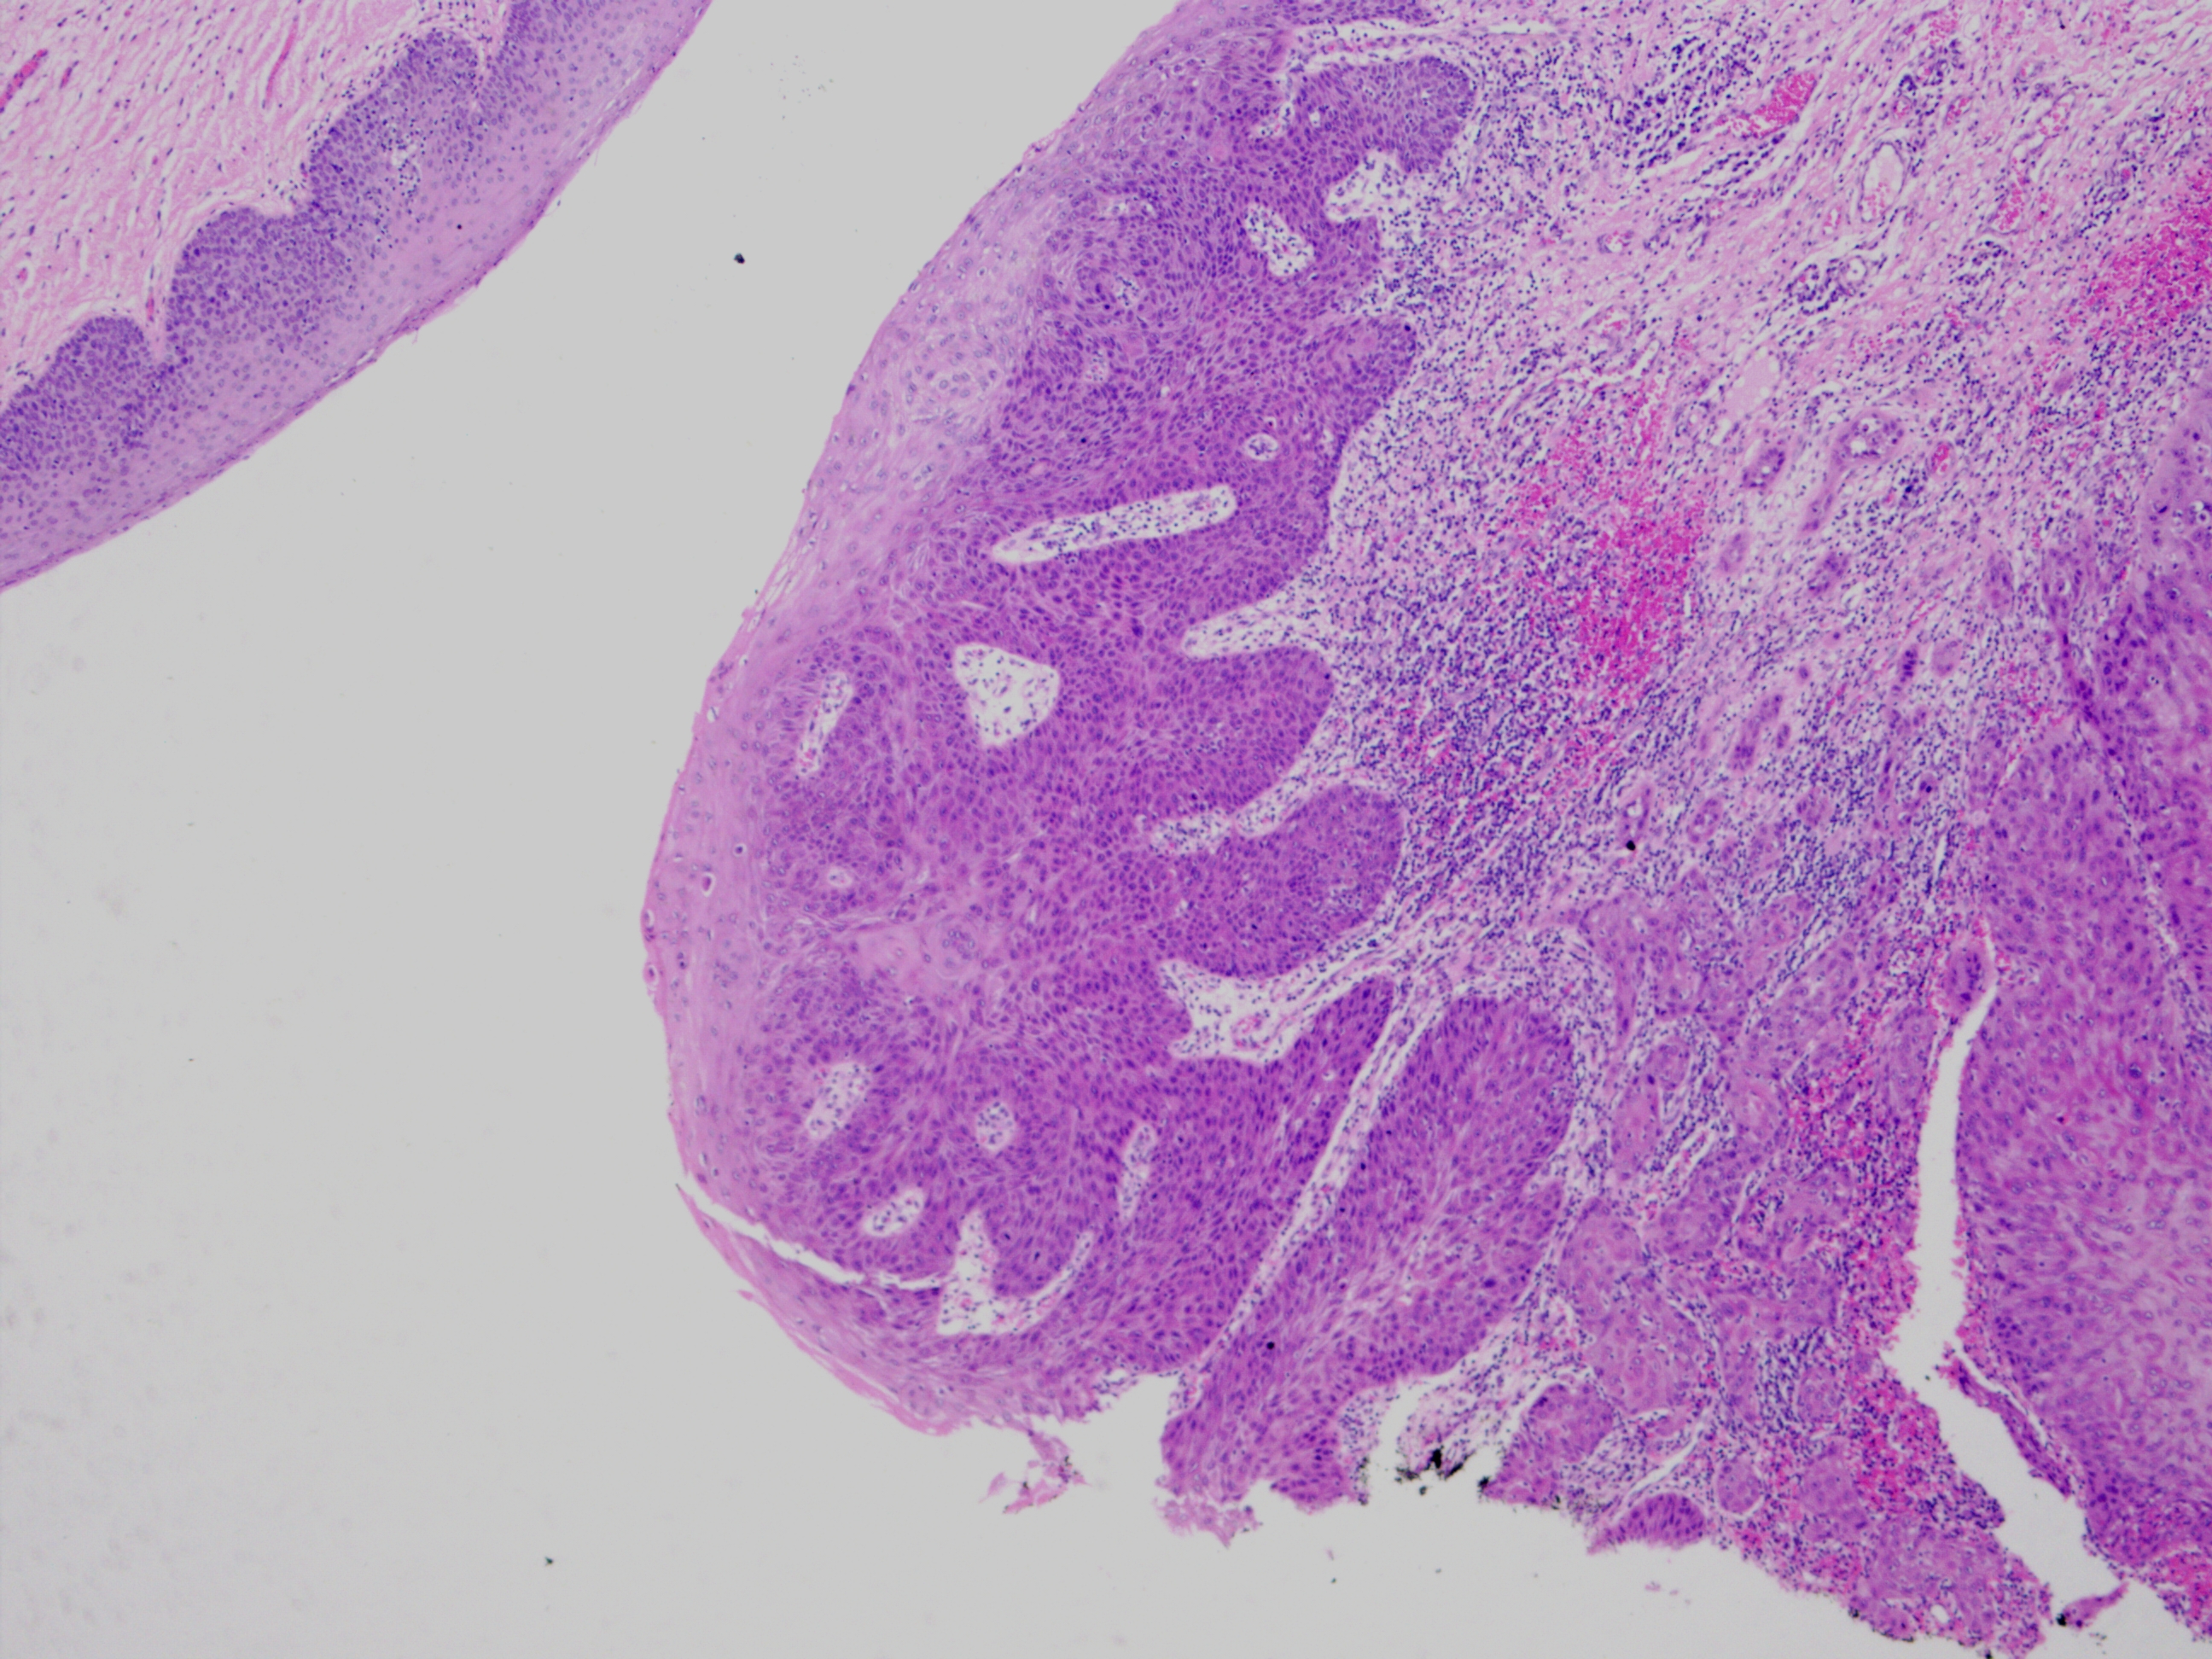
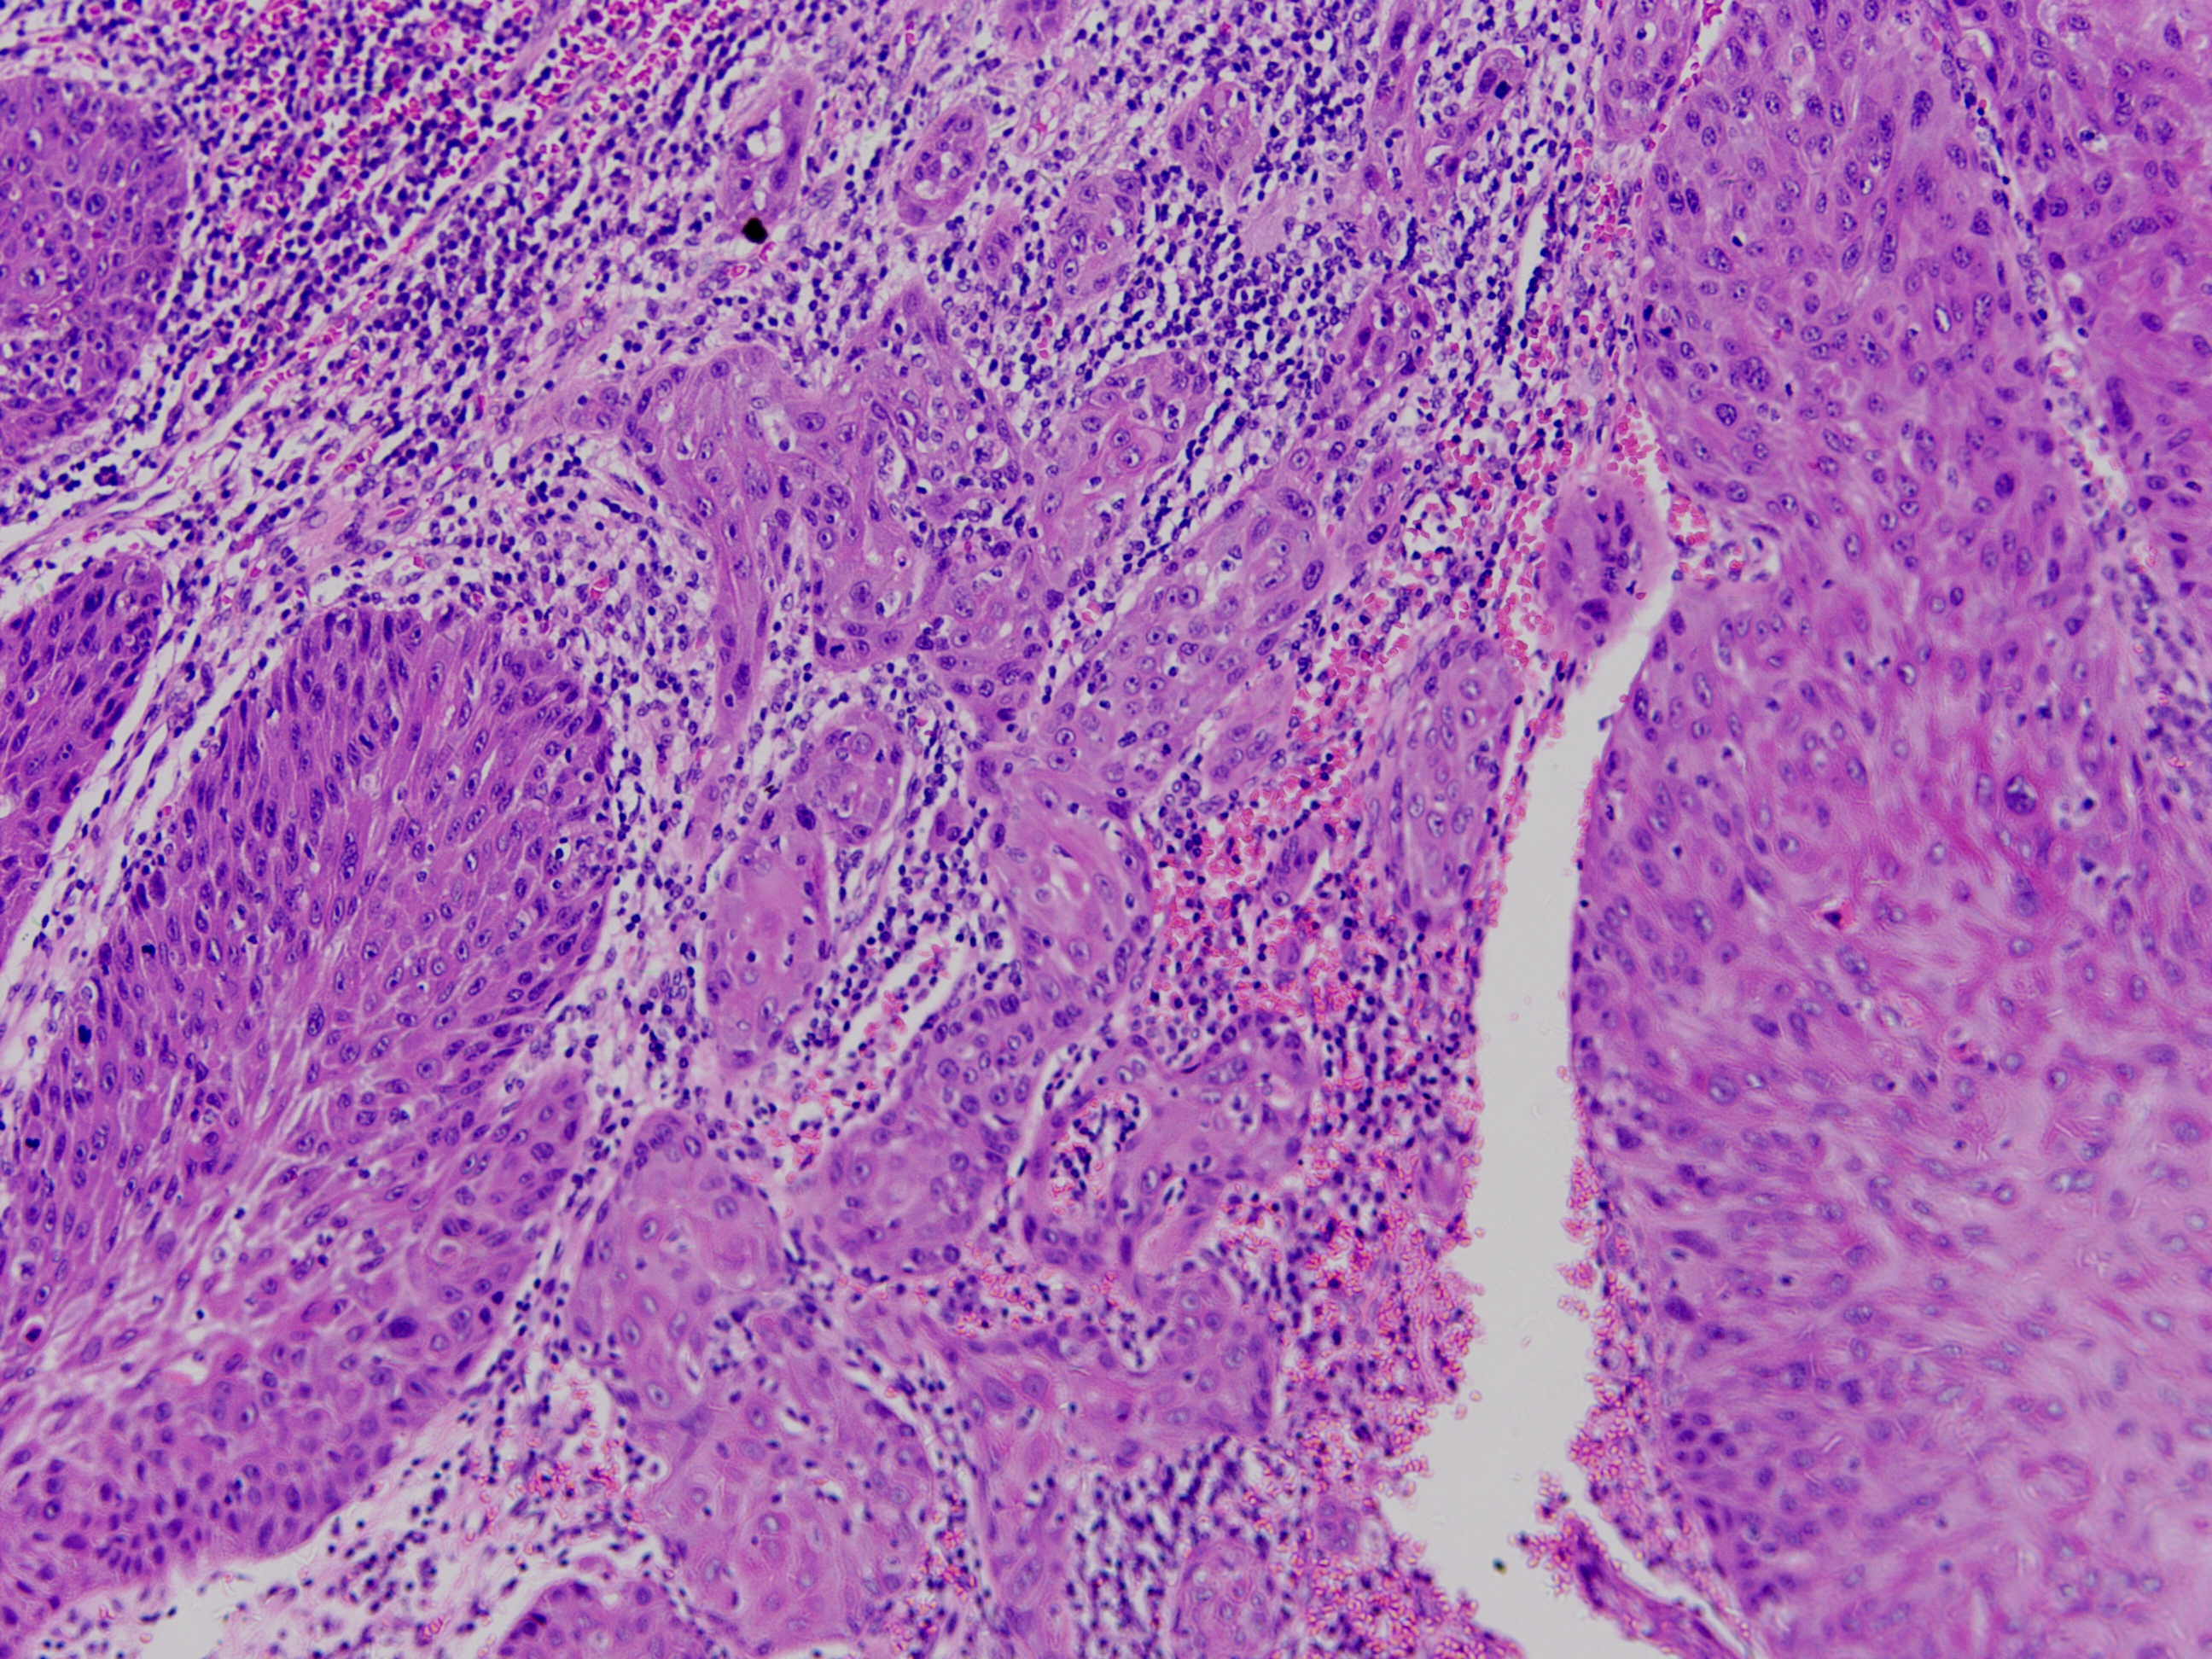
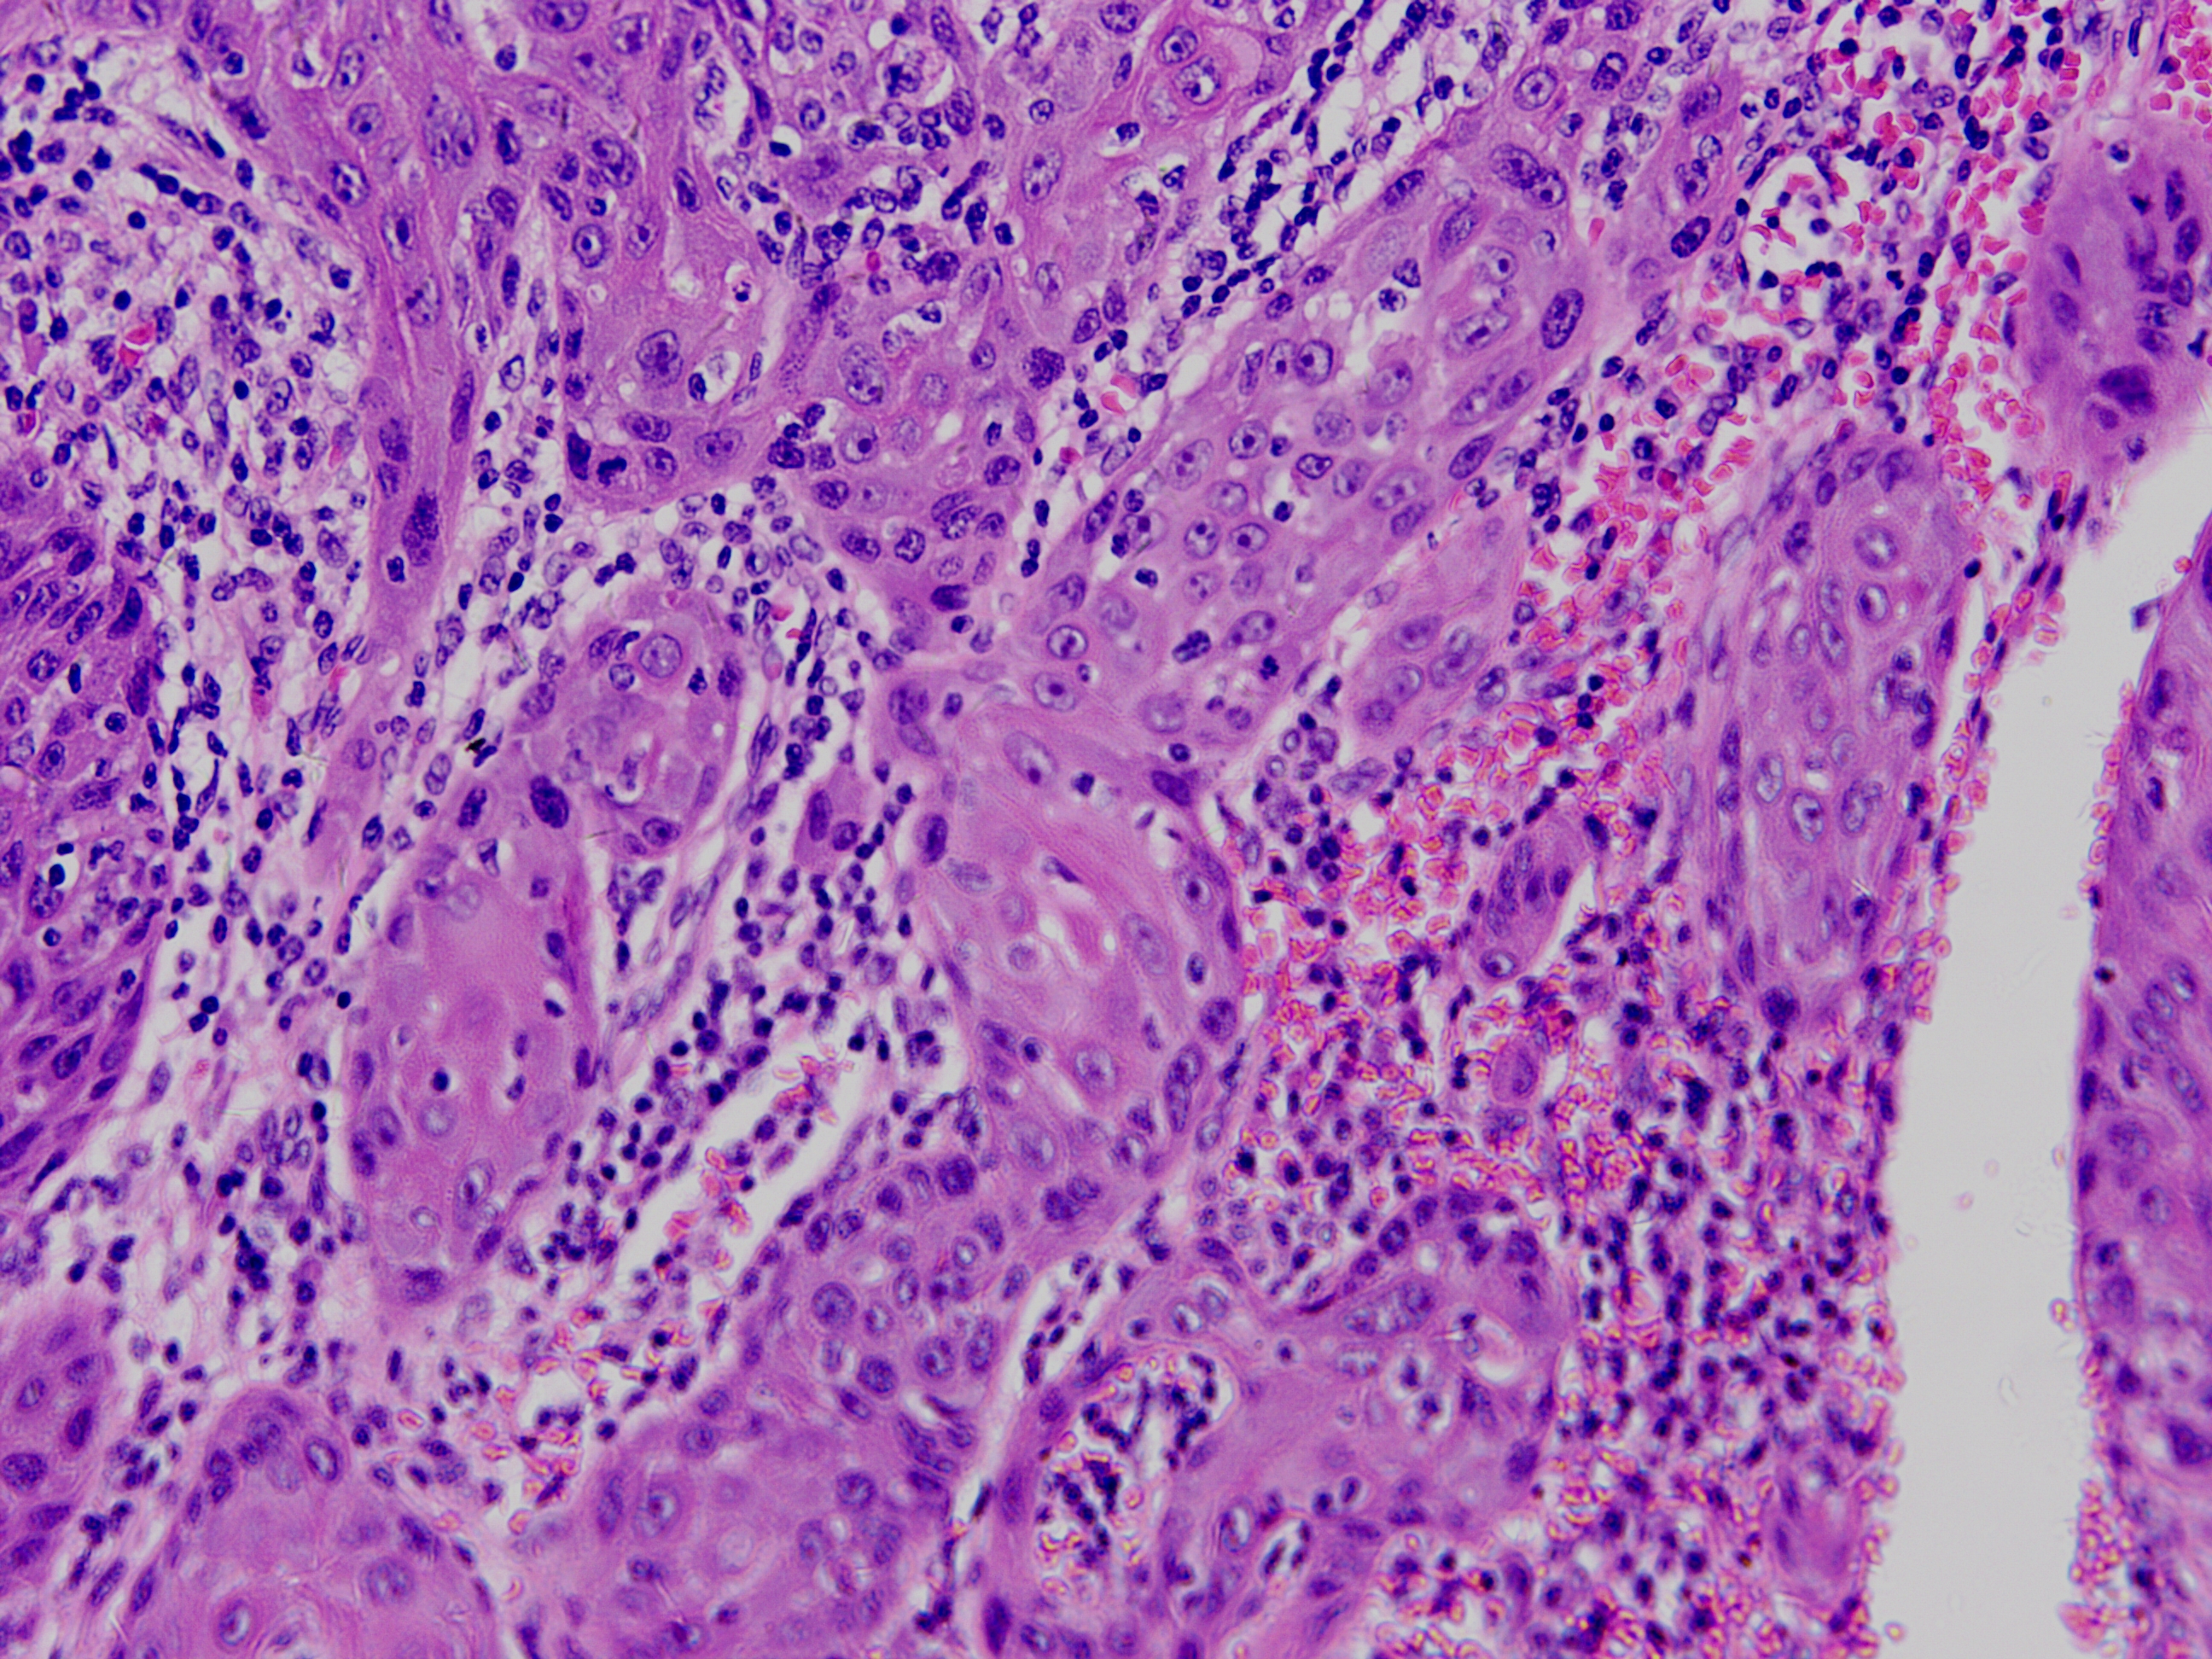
Histology of a lesion of the tongue (H&E). The pathologist photographed the tumor using 4x, 10x and 20x objectives, in that order.
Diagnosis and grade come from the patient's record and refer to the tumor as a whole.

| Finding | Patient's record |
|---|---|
| Diagnosis | oral squamous cell carcinoma |
| Histologic grade | moderately differentiated |